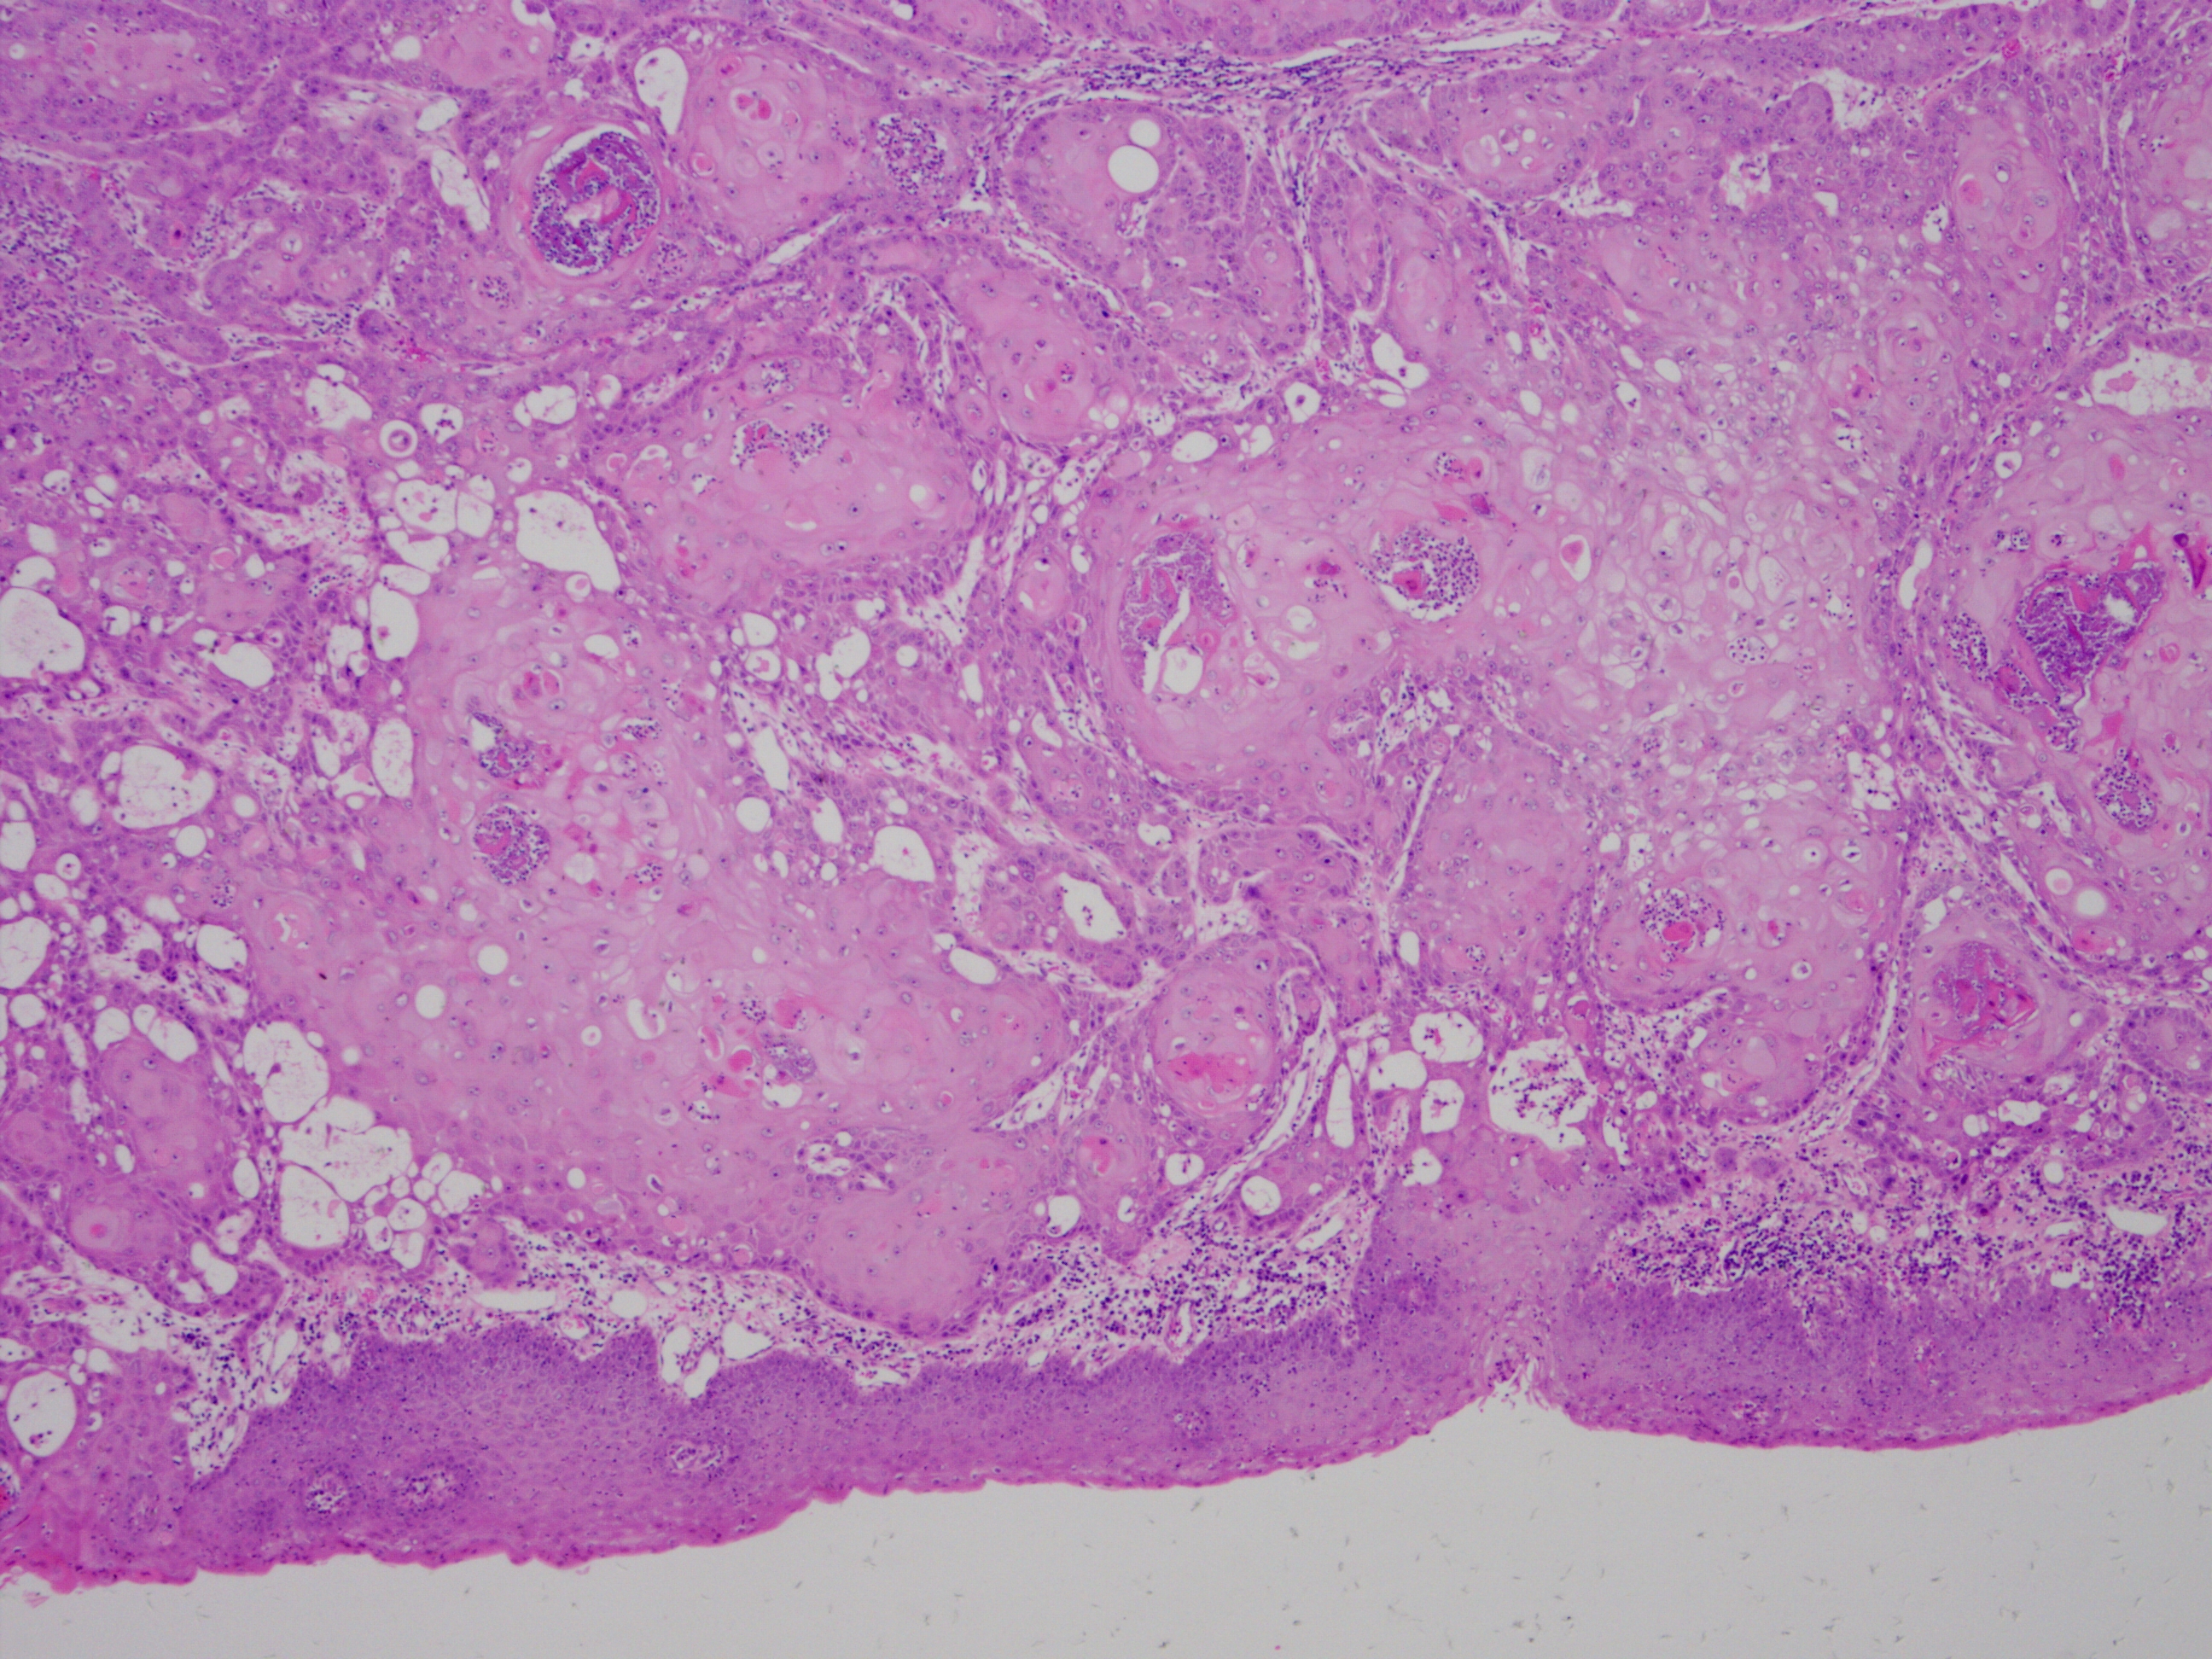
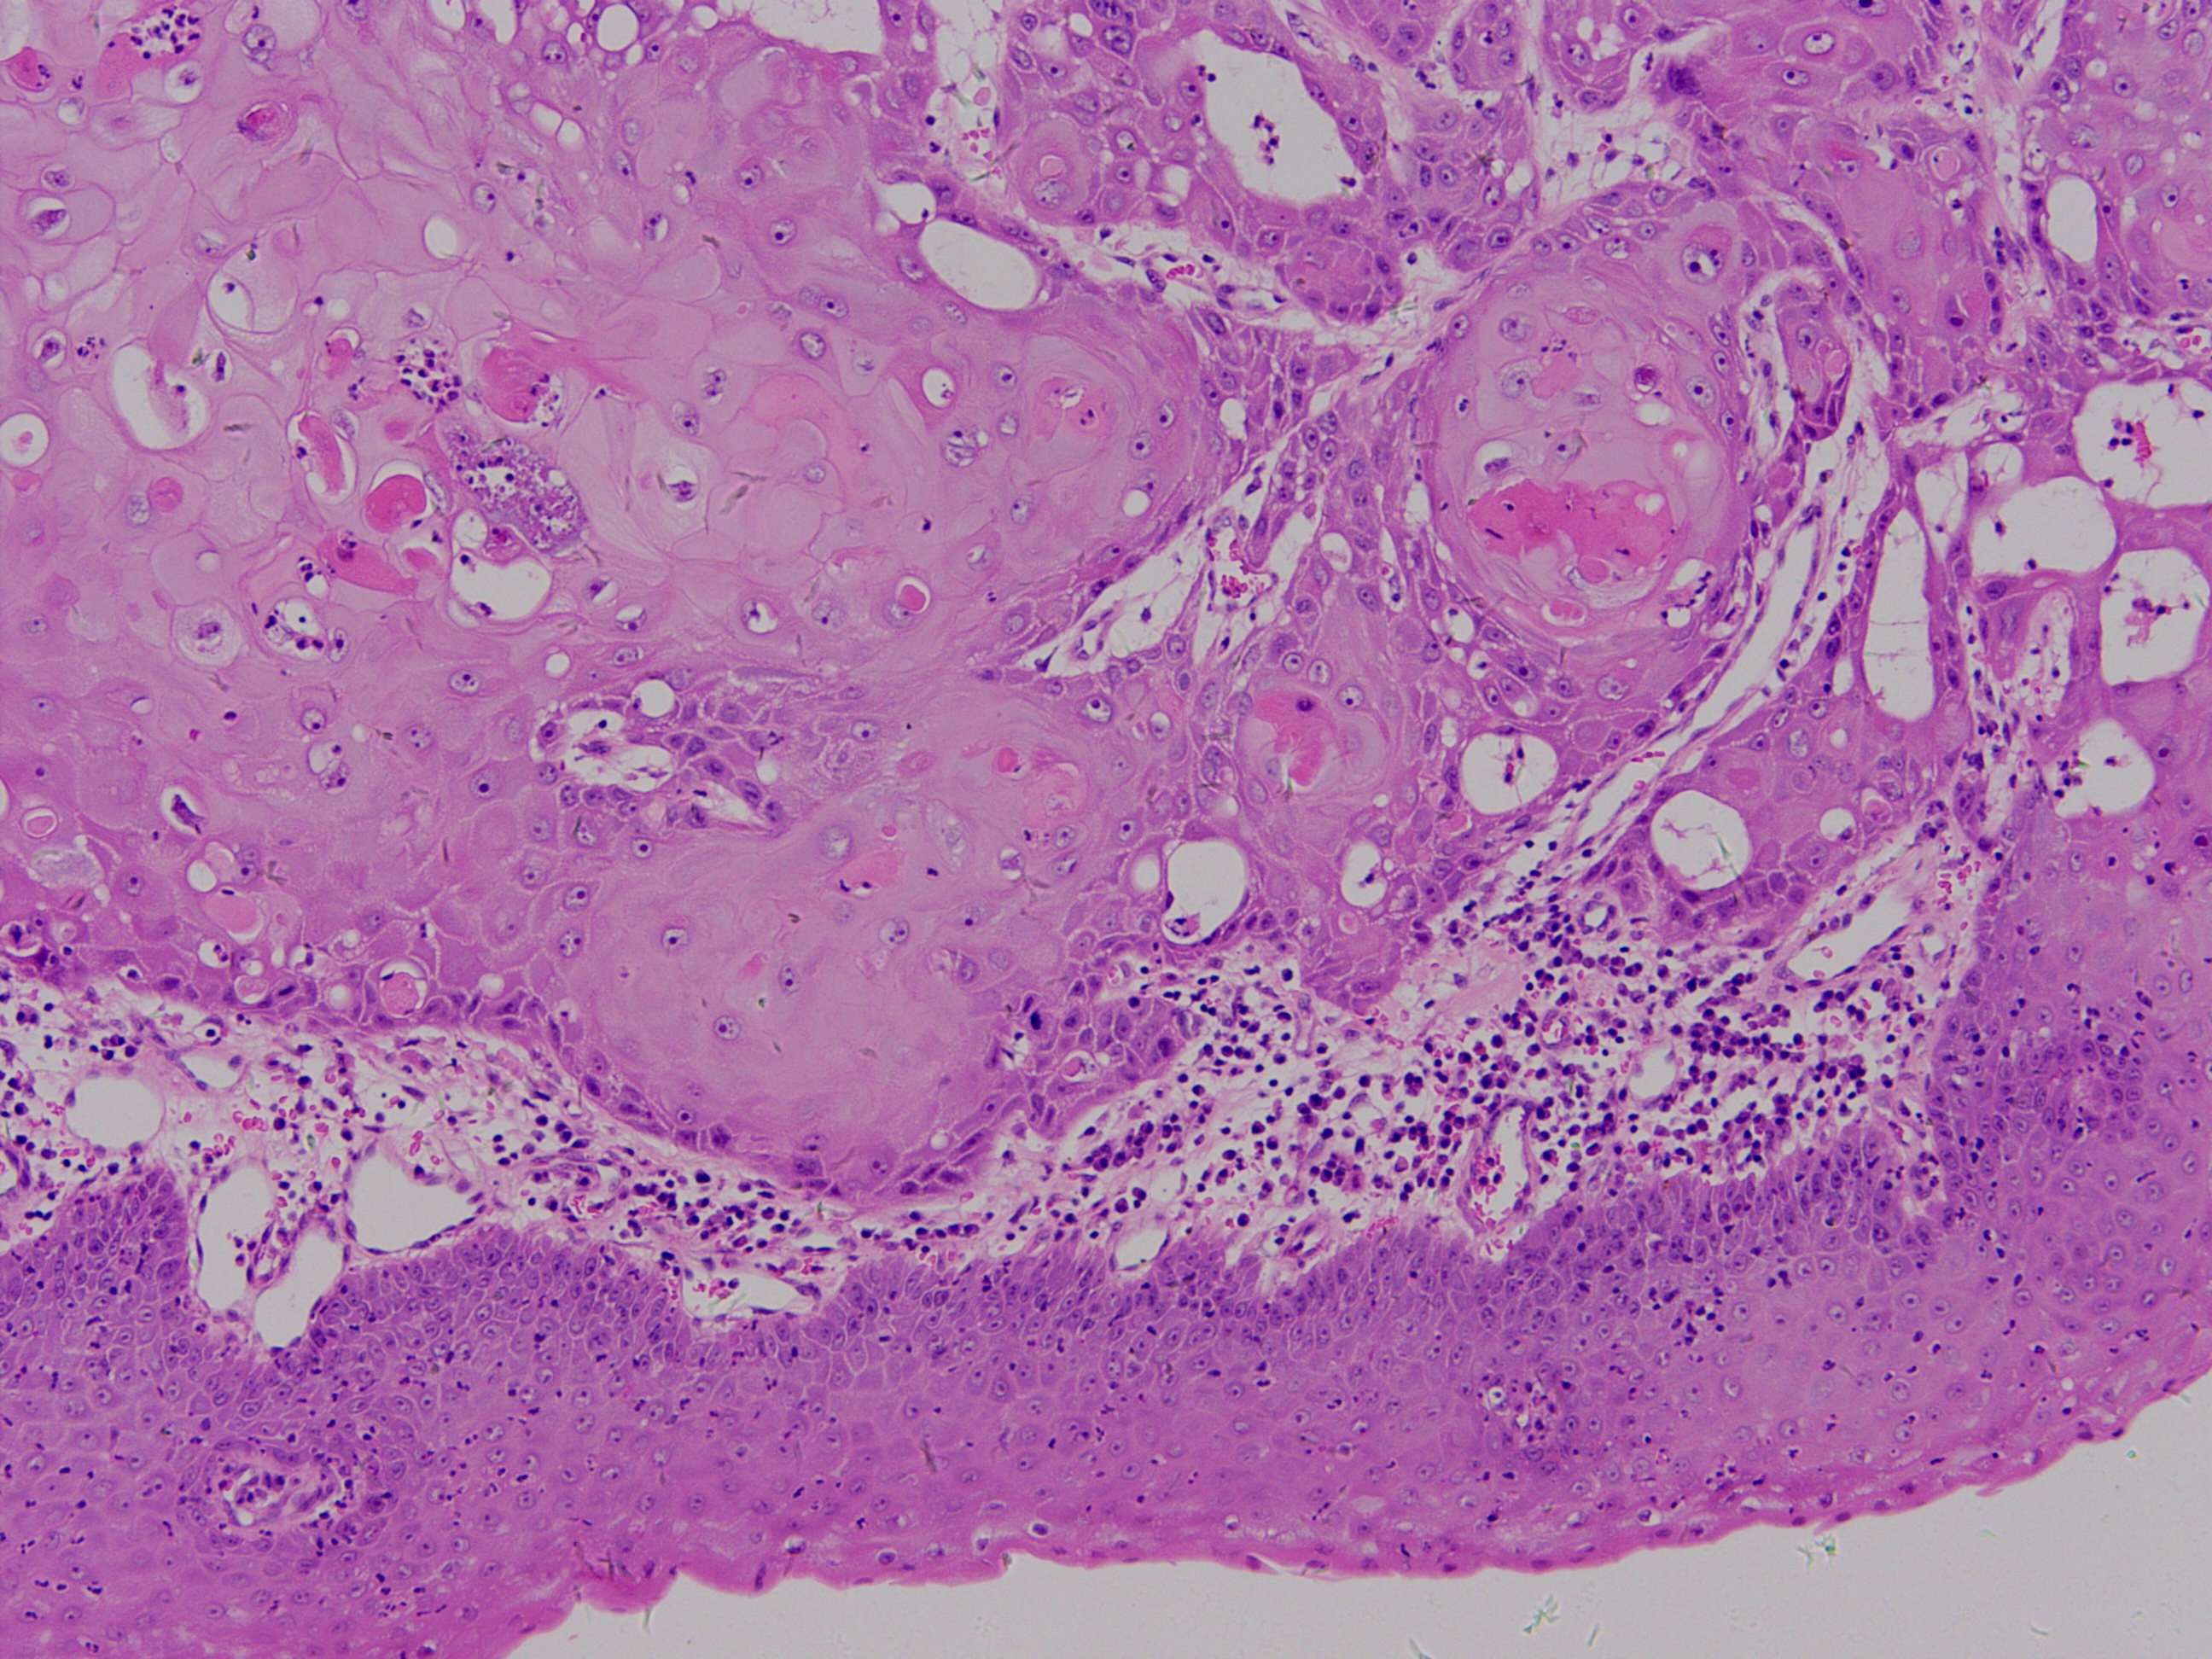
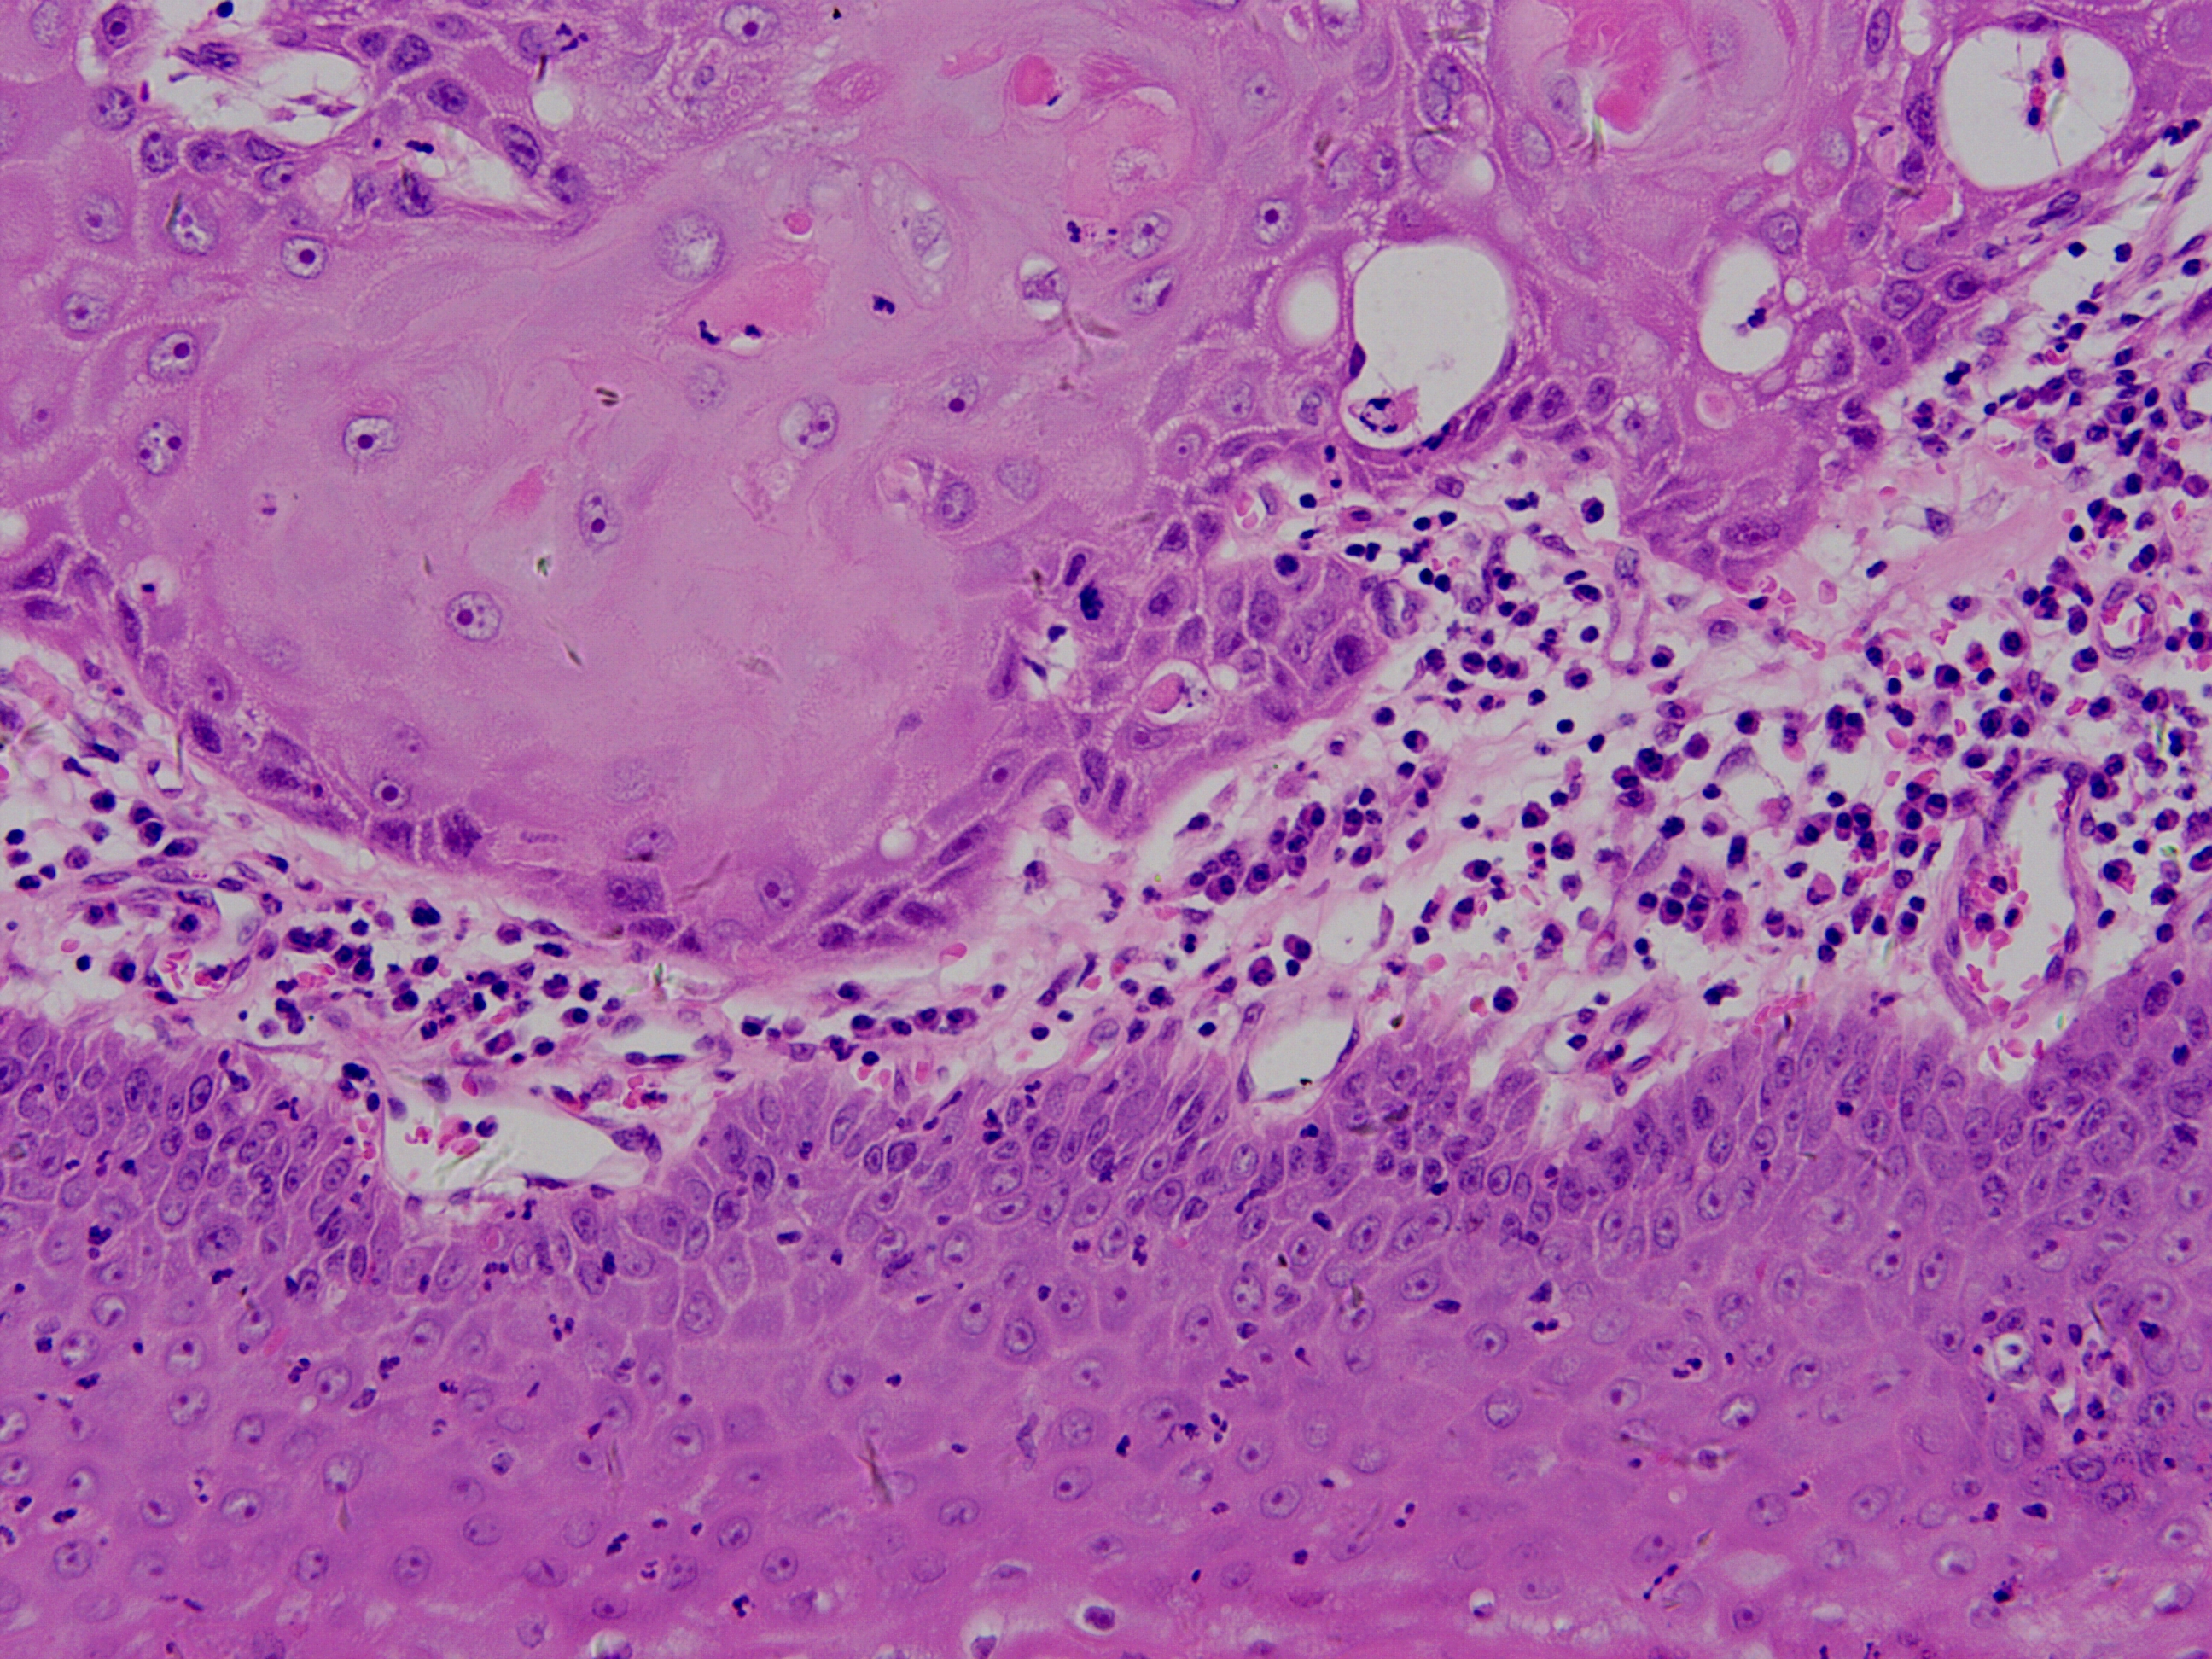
Light microscopy, hematoxylin and eosin stain, tissue from the tongue. In view is the tumor at ×40, ×100 and ×200, in that order.
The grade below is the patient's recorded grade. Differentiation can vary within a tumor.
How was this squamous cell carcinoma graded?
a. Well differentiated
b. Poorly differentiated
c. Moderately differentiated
Answer: a. Well differentiated.